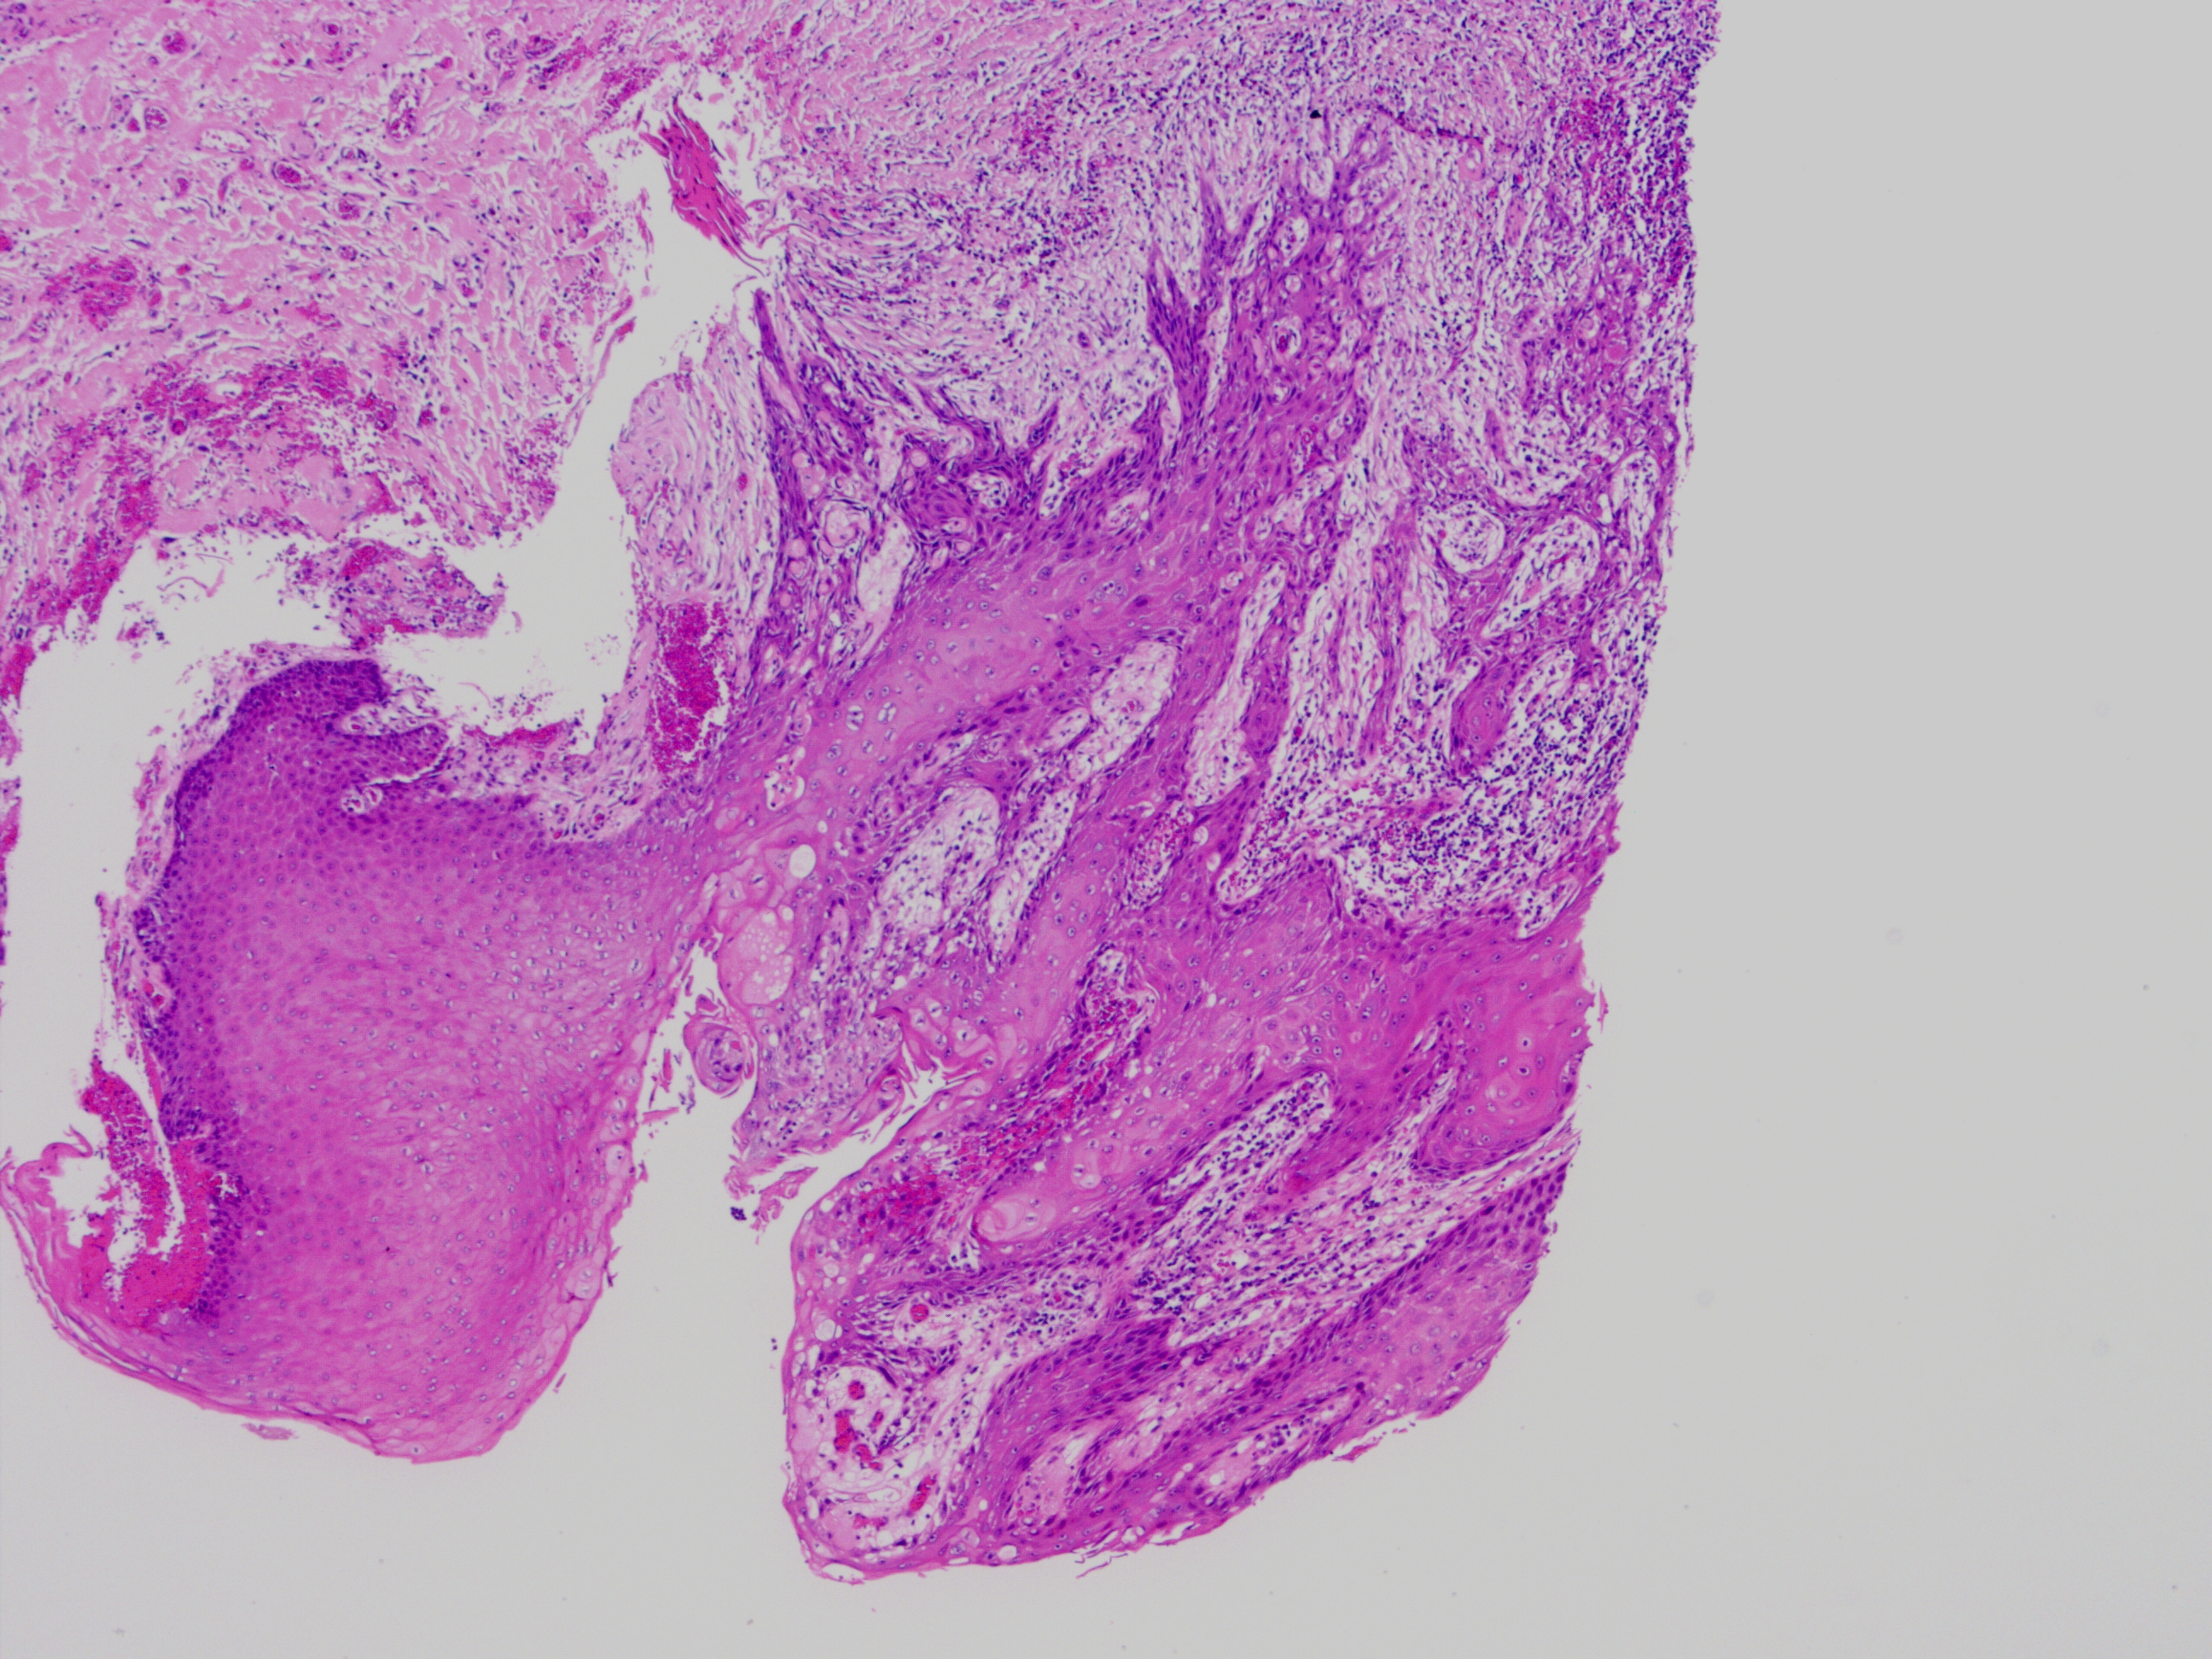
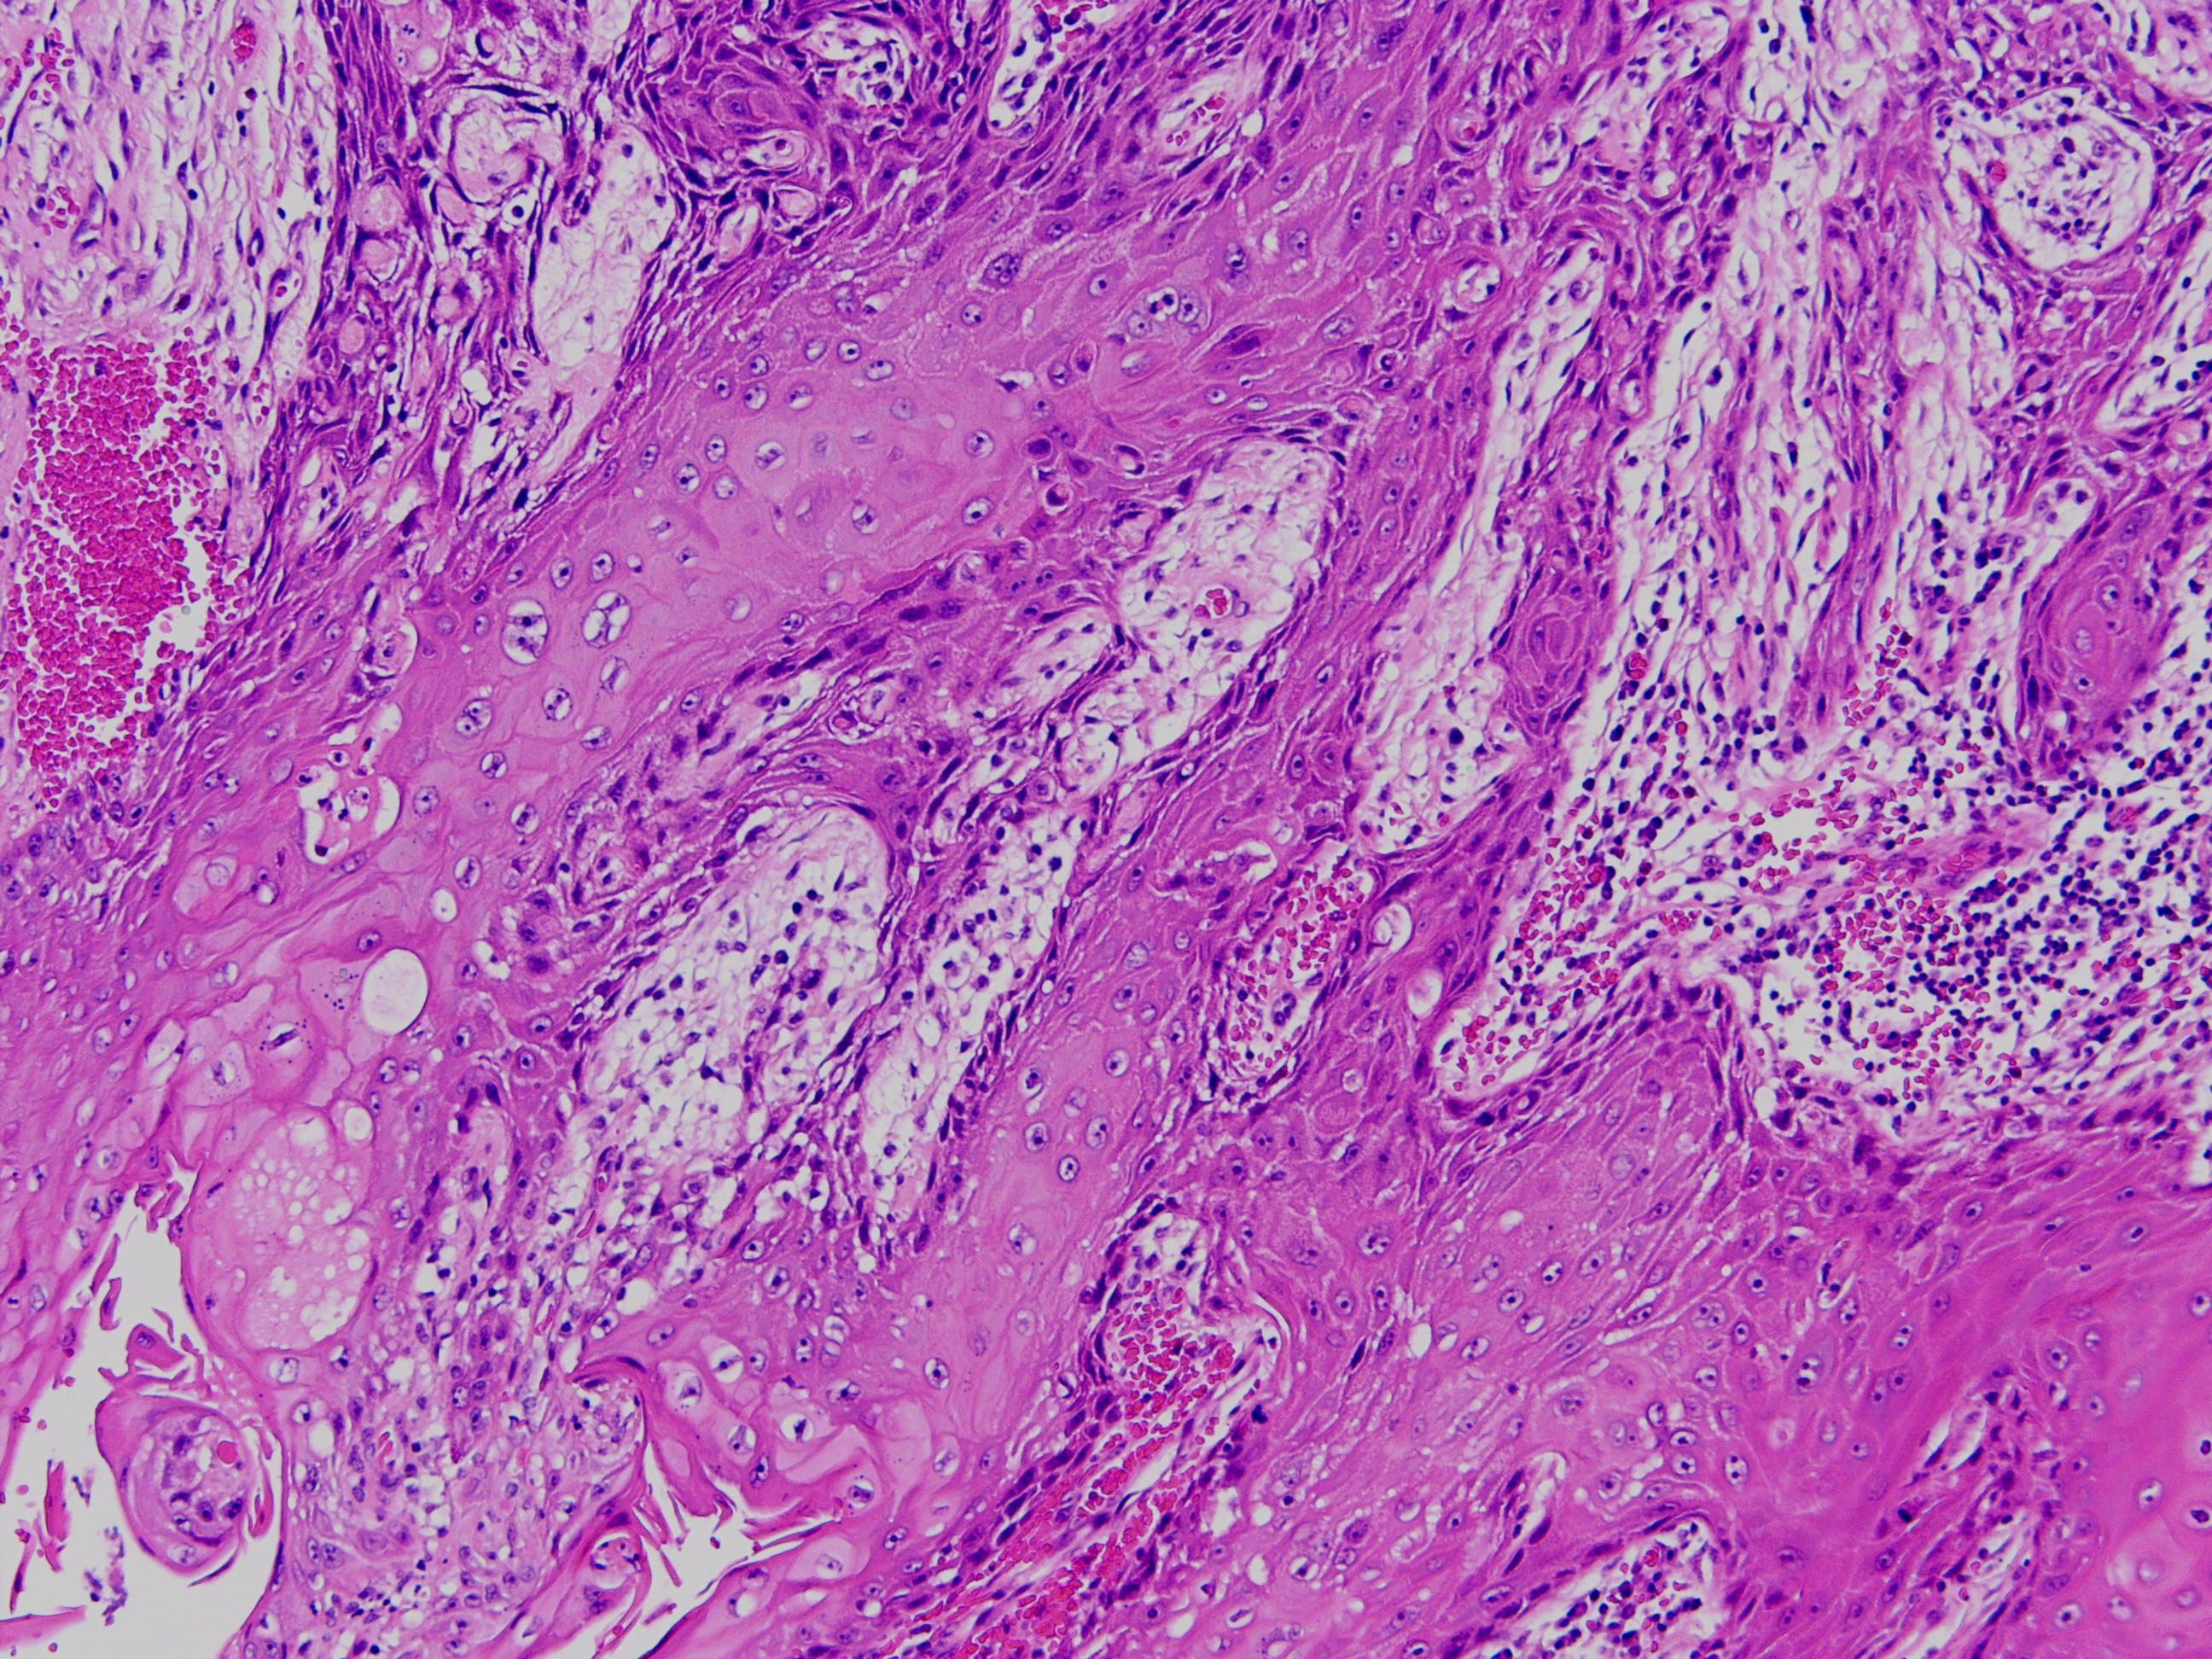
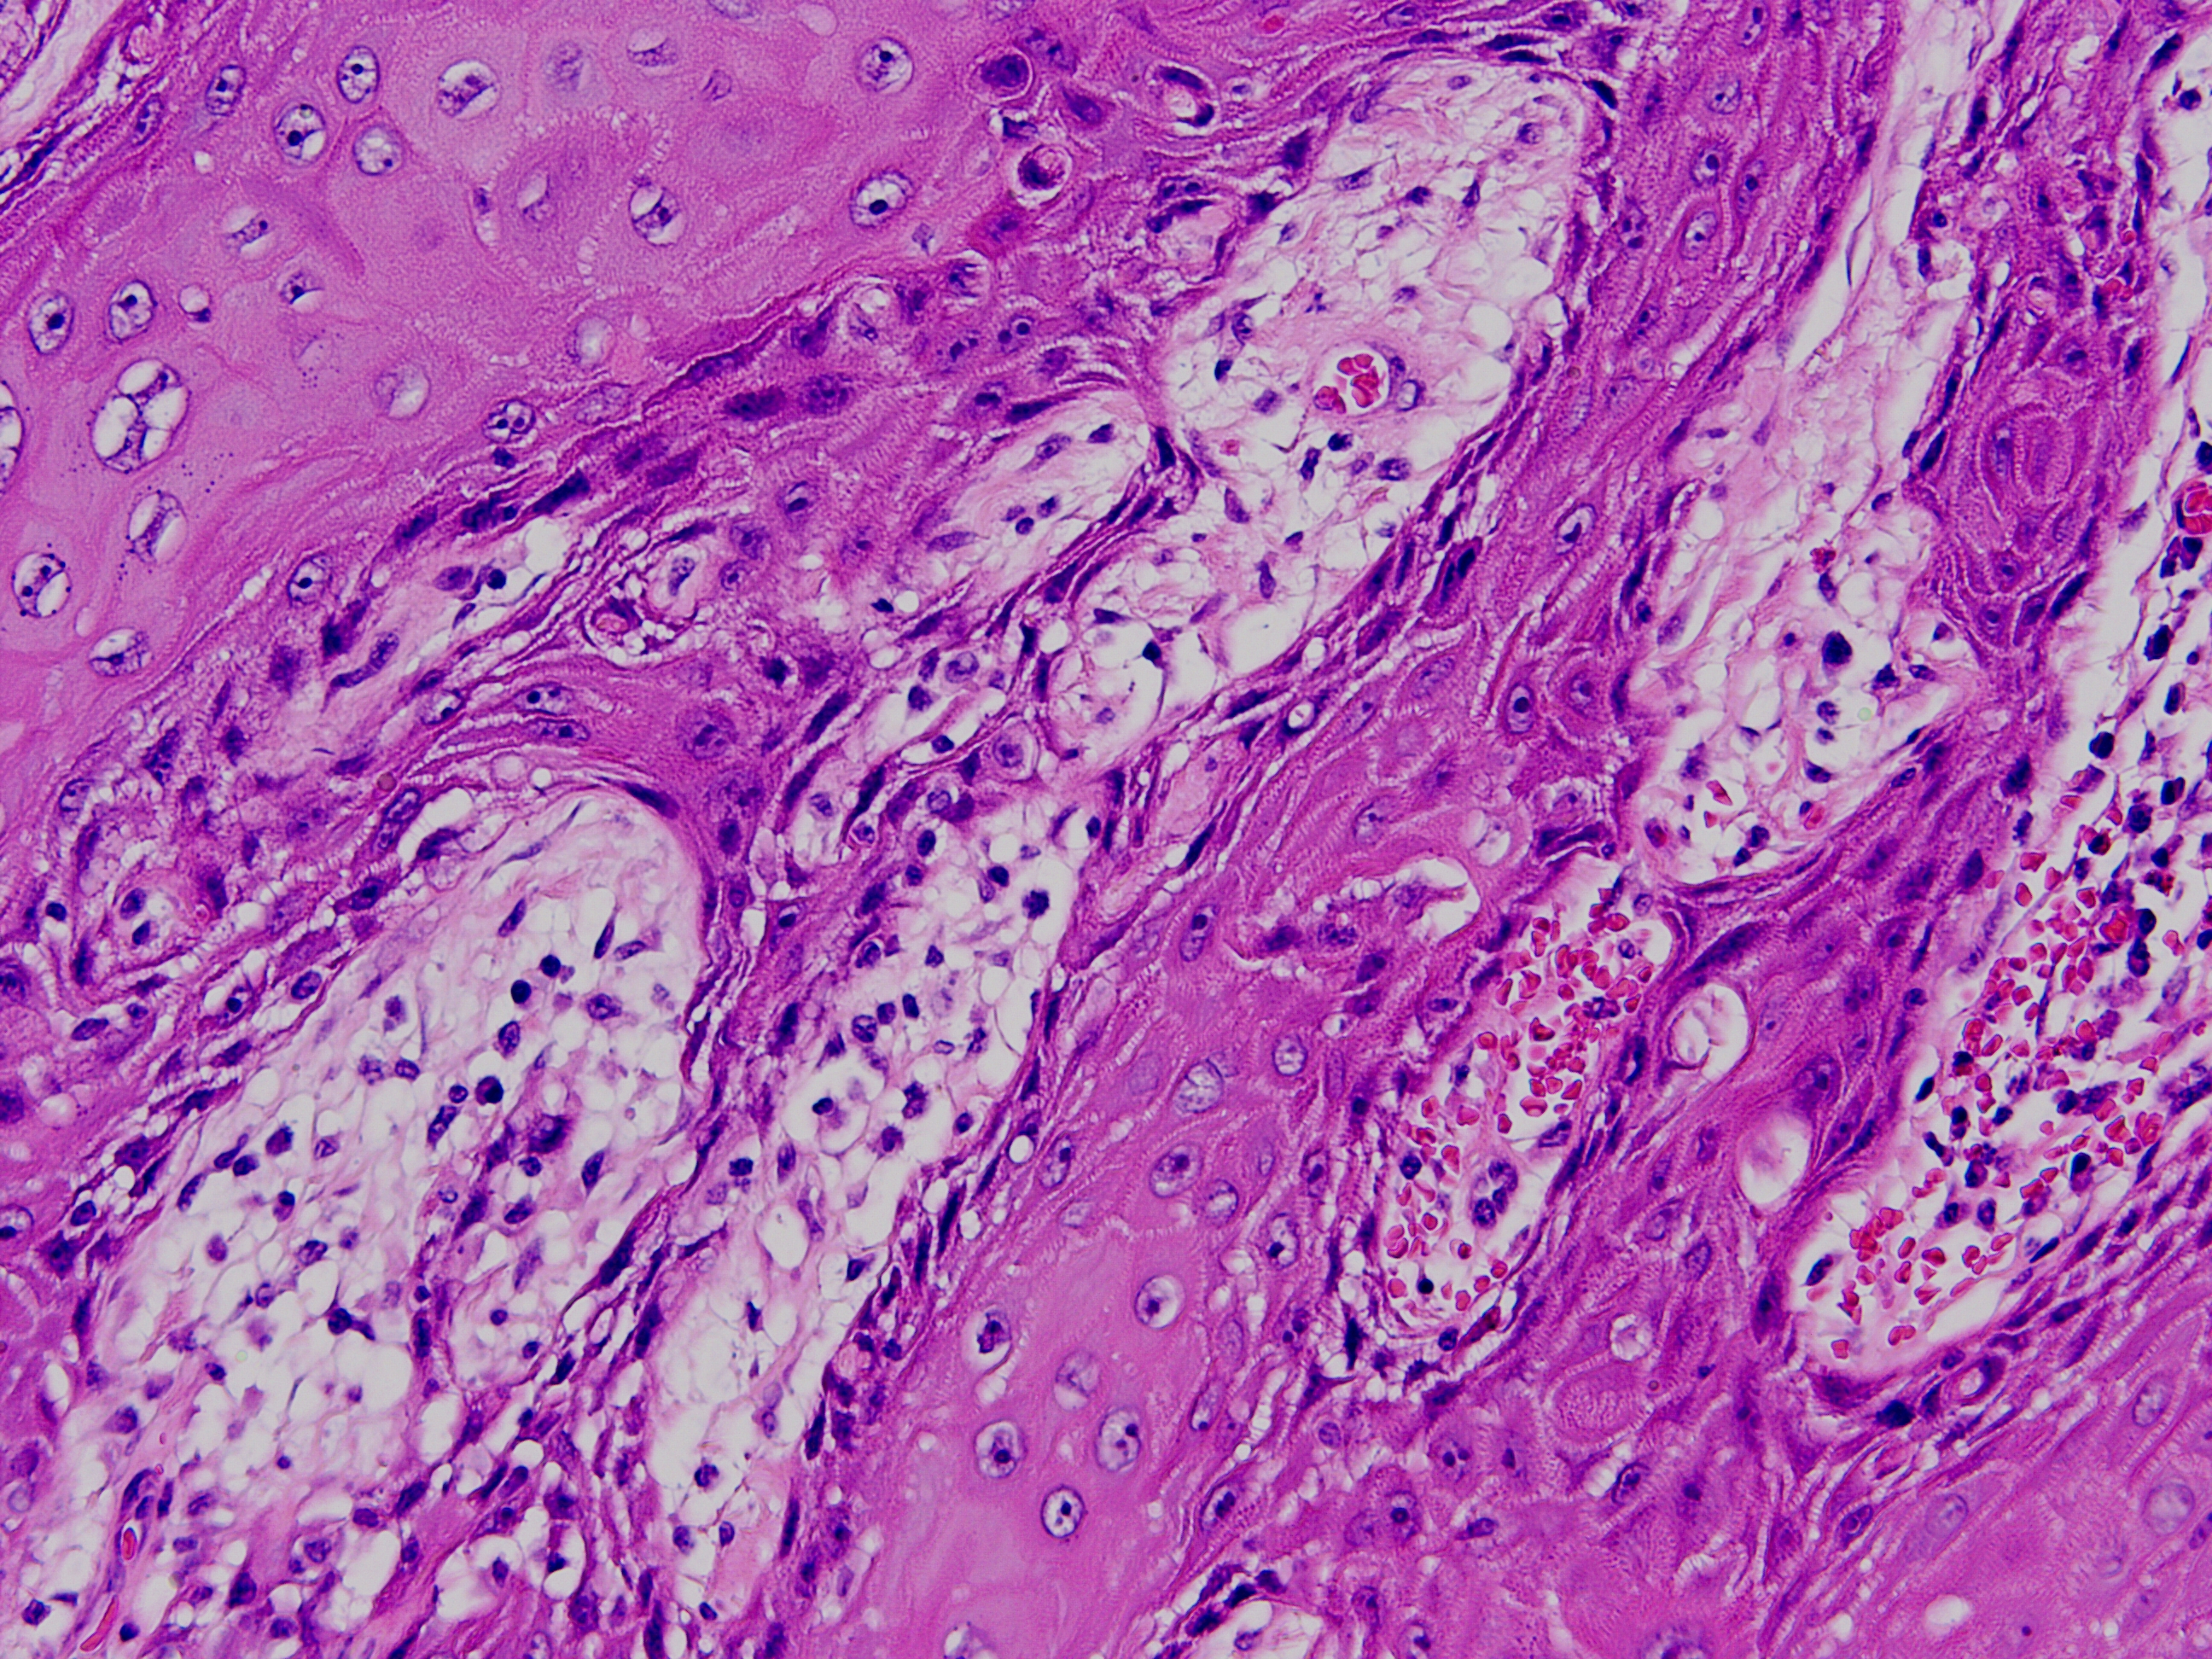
Hematoxylin and eosin section from the gingiva or jaw, with the tumor photographed through the microscope at total magnifications of 40×, 100× and 200×, in that order.
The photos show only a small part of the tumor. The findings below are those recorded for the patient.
The tumor was diagnosed as squamous cell carcinoma (SCC), moderately differentiated. No evidence of perineural invasion (PNI), intravascular tumor emboli or regional lymph node metastasis is recorded. The surgical margin was recorded as negative.